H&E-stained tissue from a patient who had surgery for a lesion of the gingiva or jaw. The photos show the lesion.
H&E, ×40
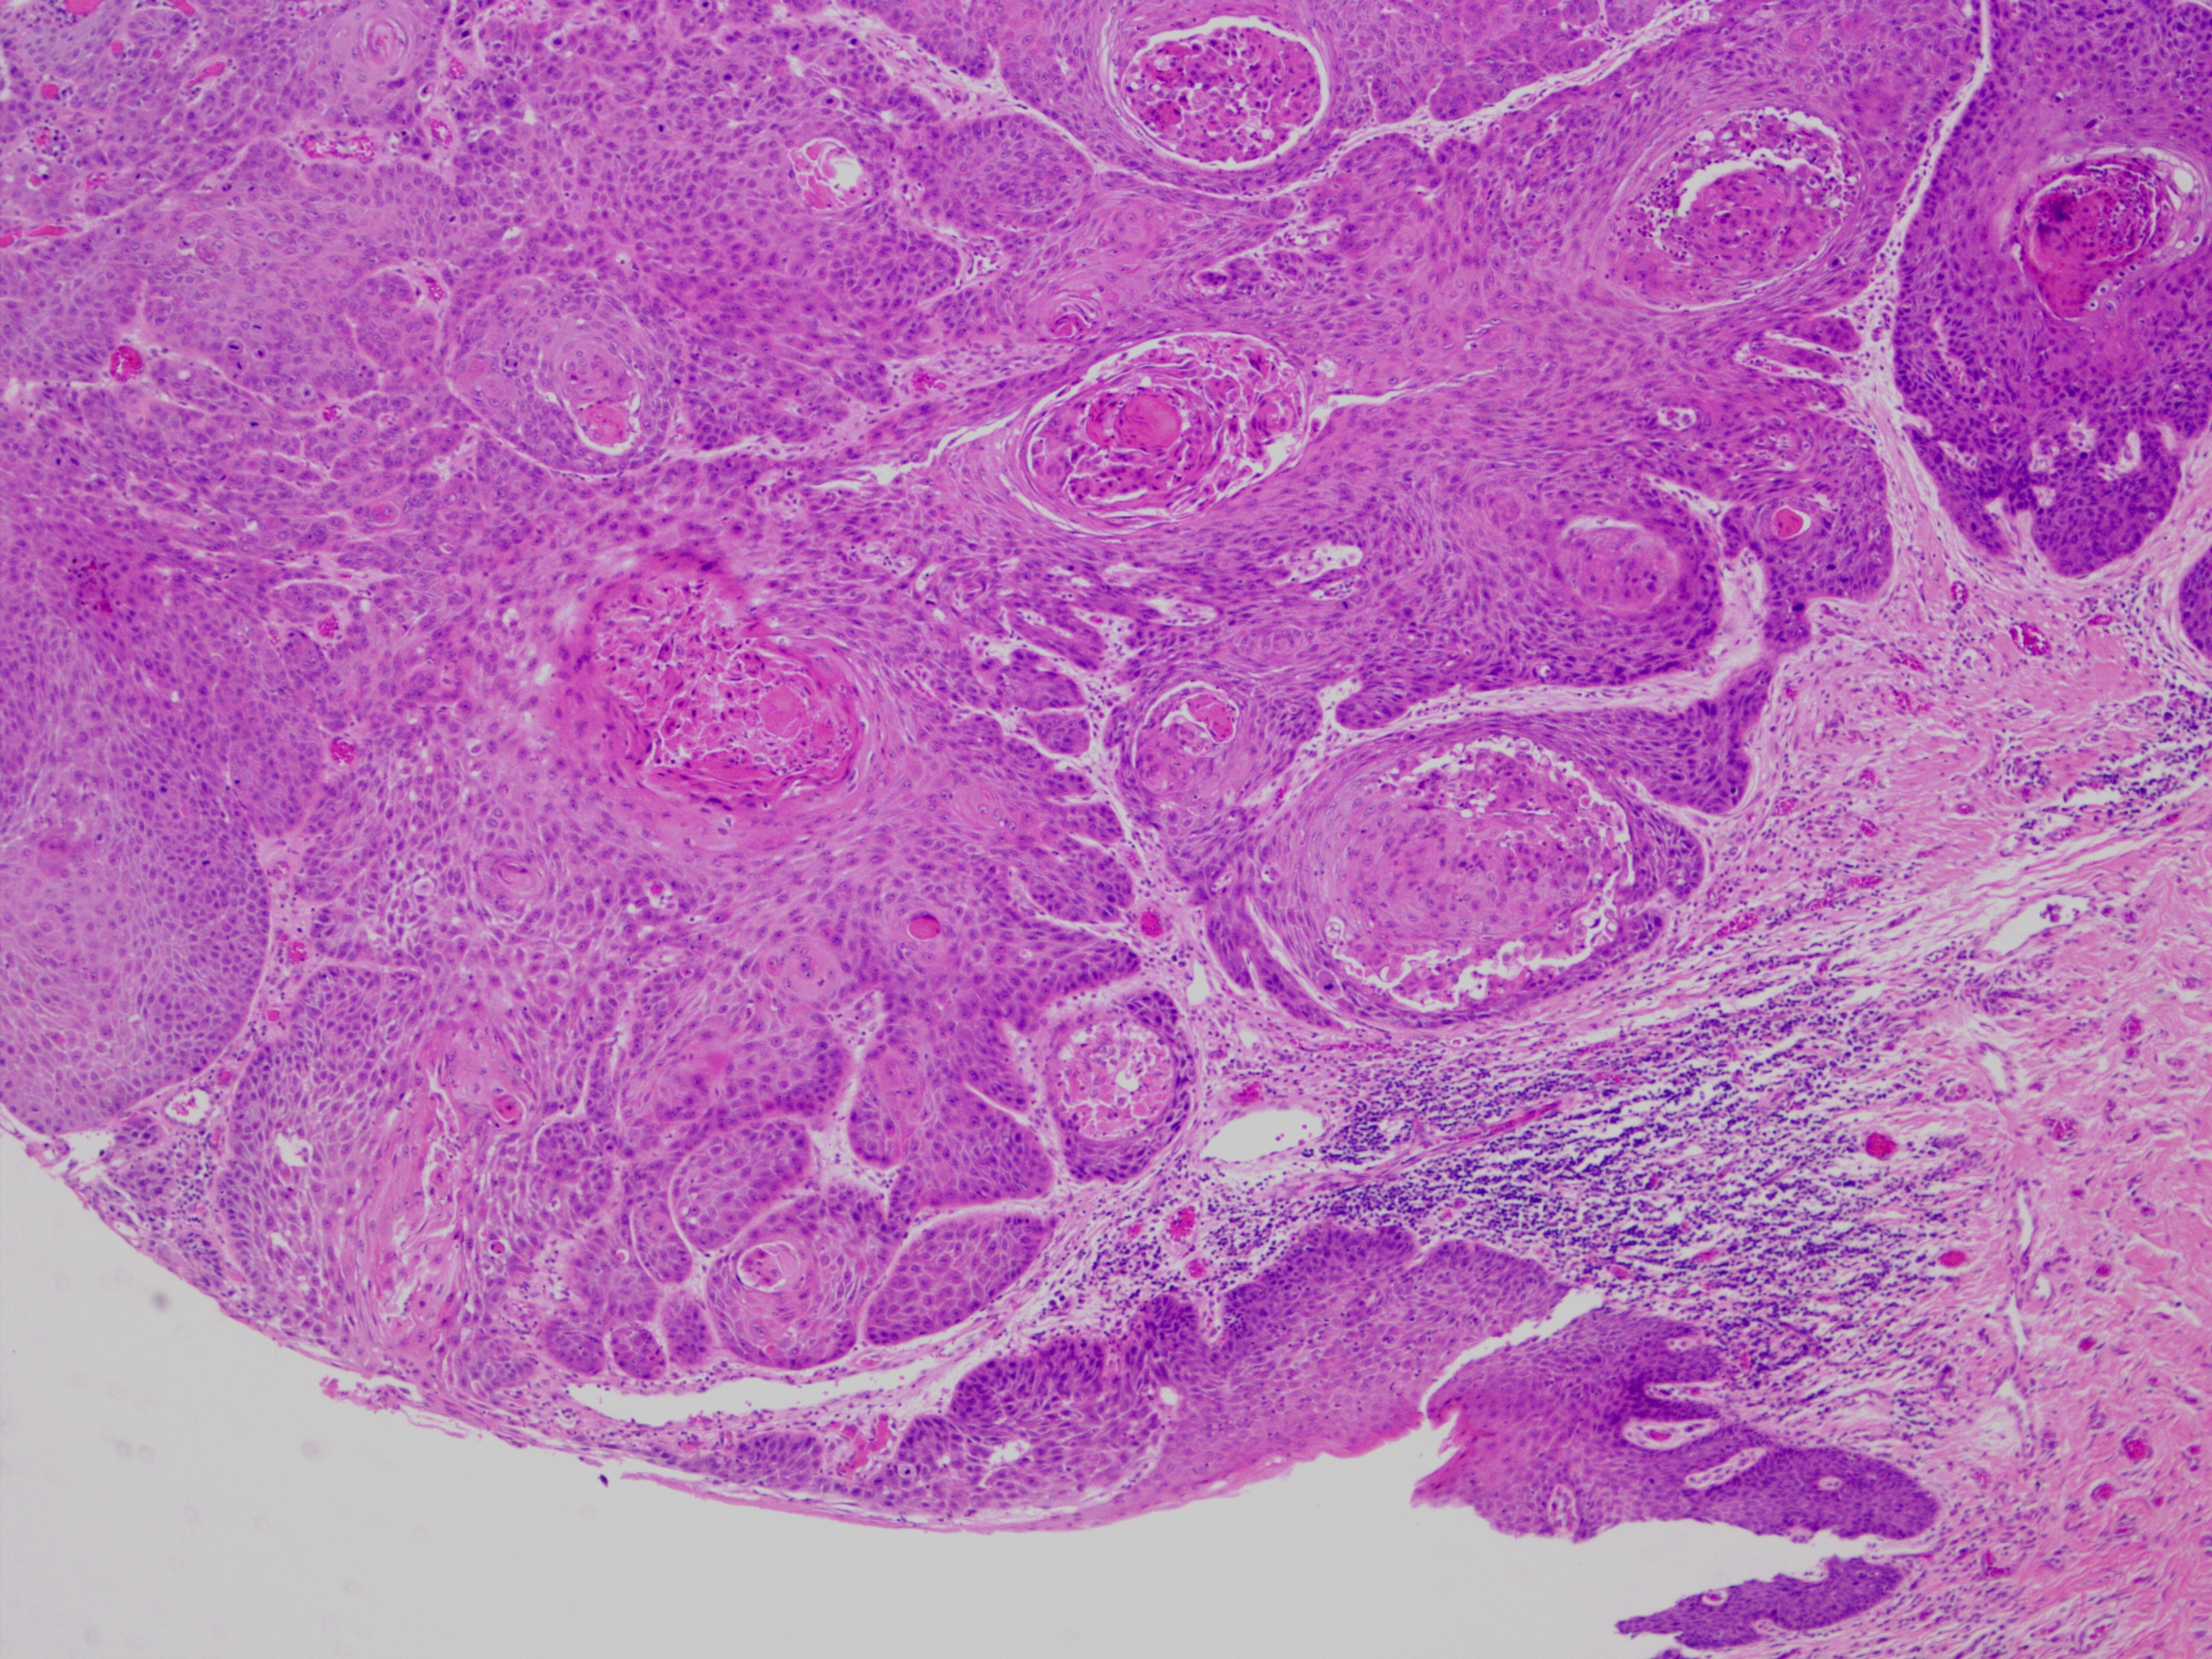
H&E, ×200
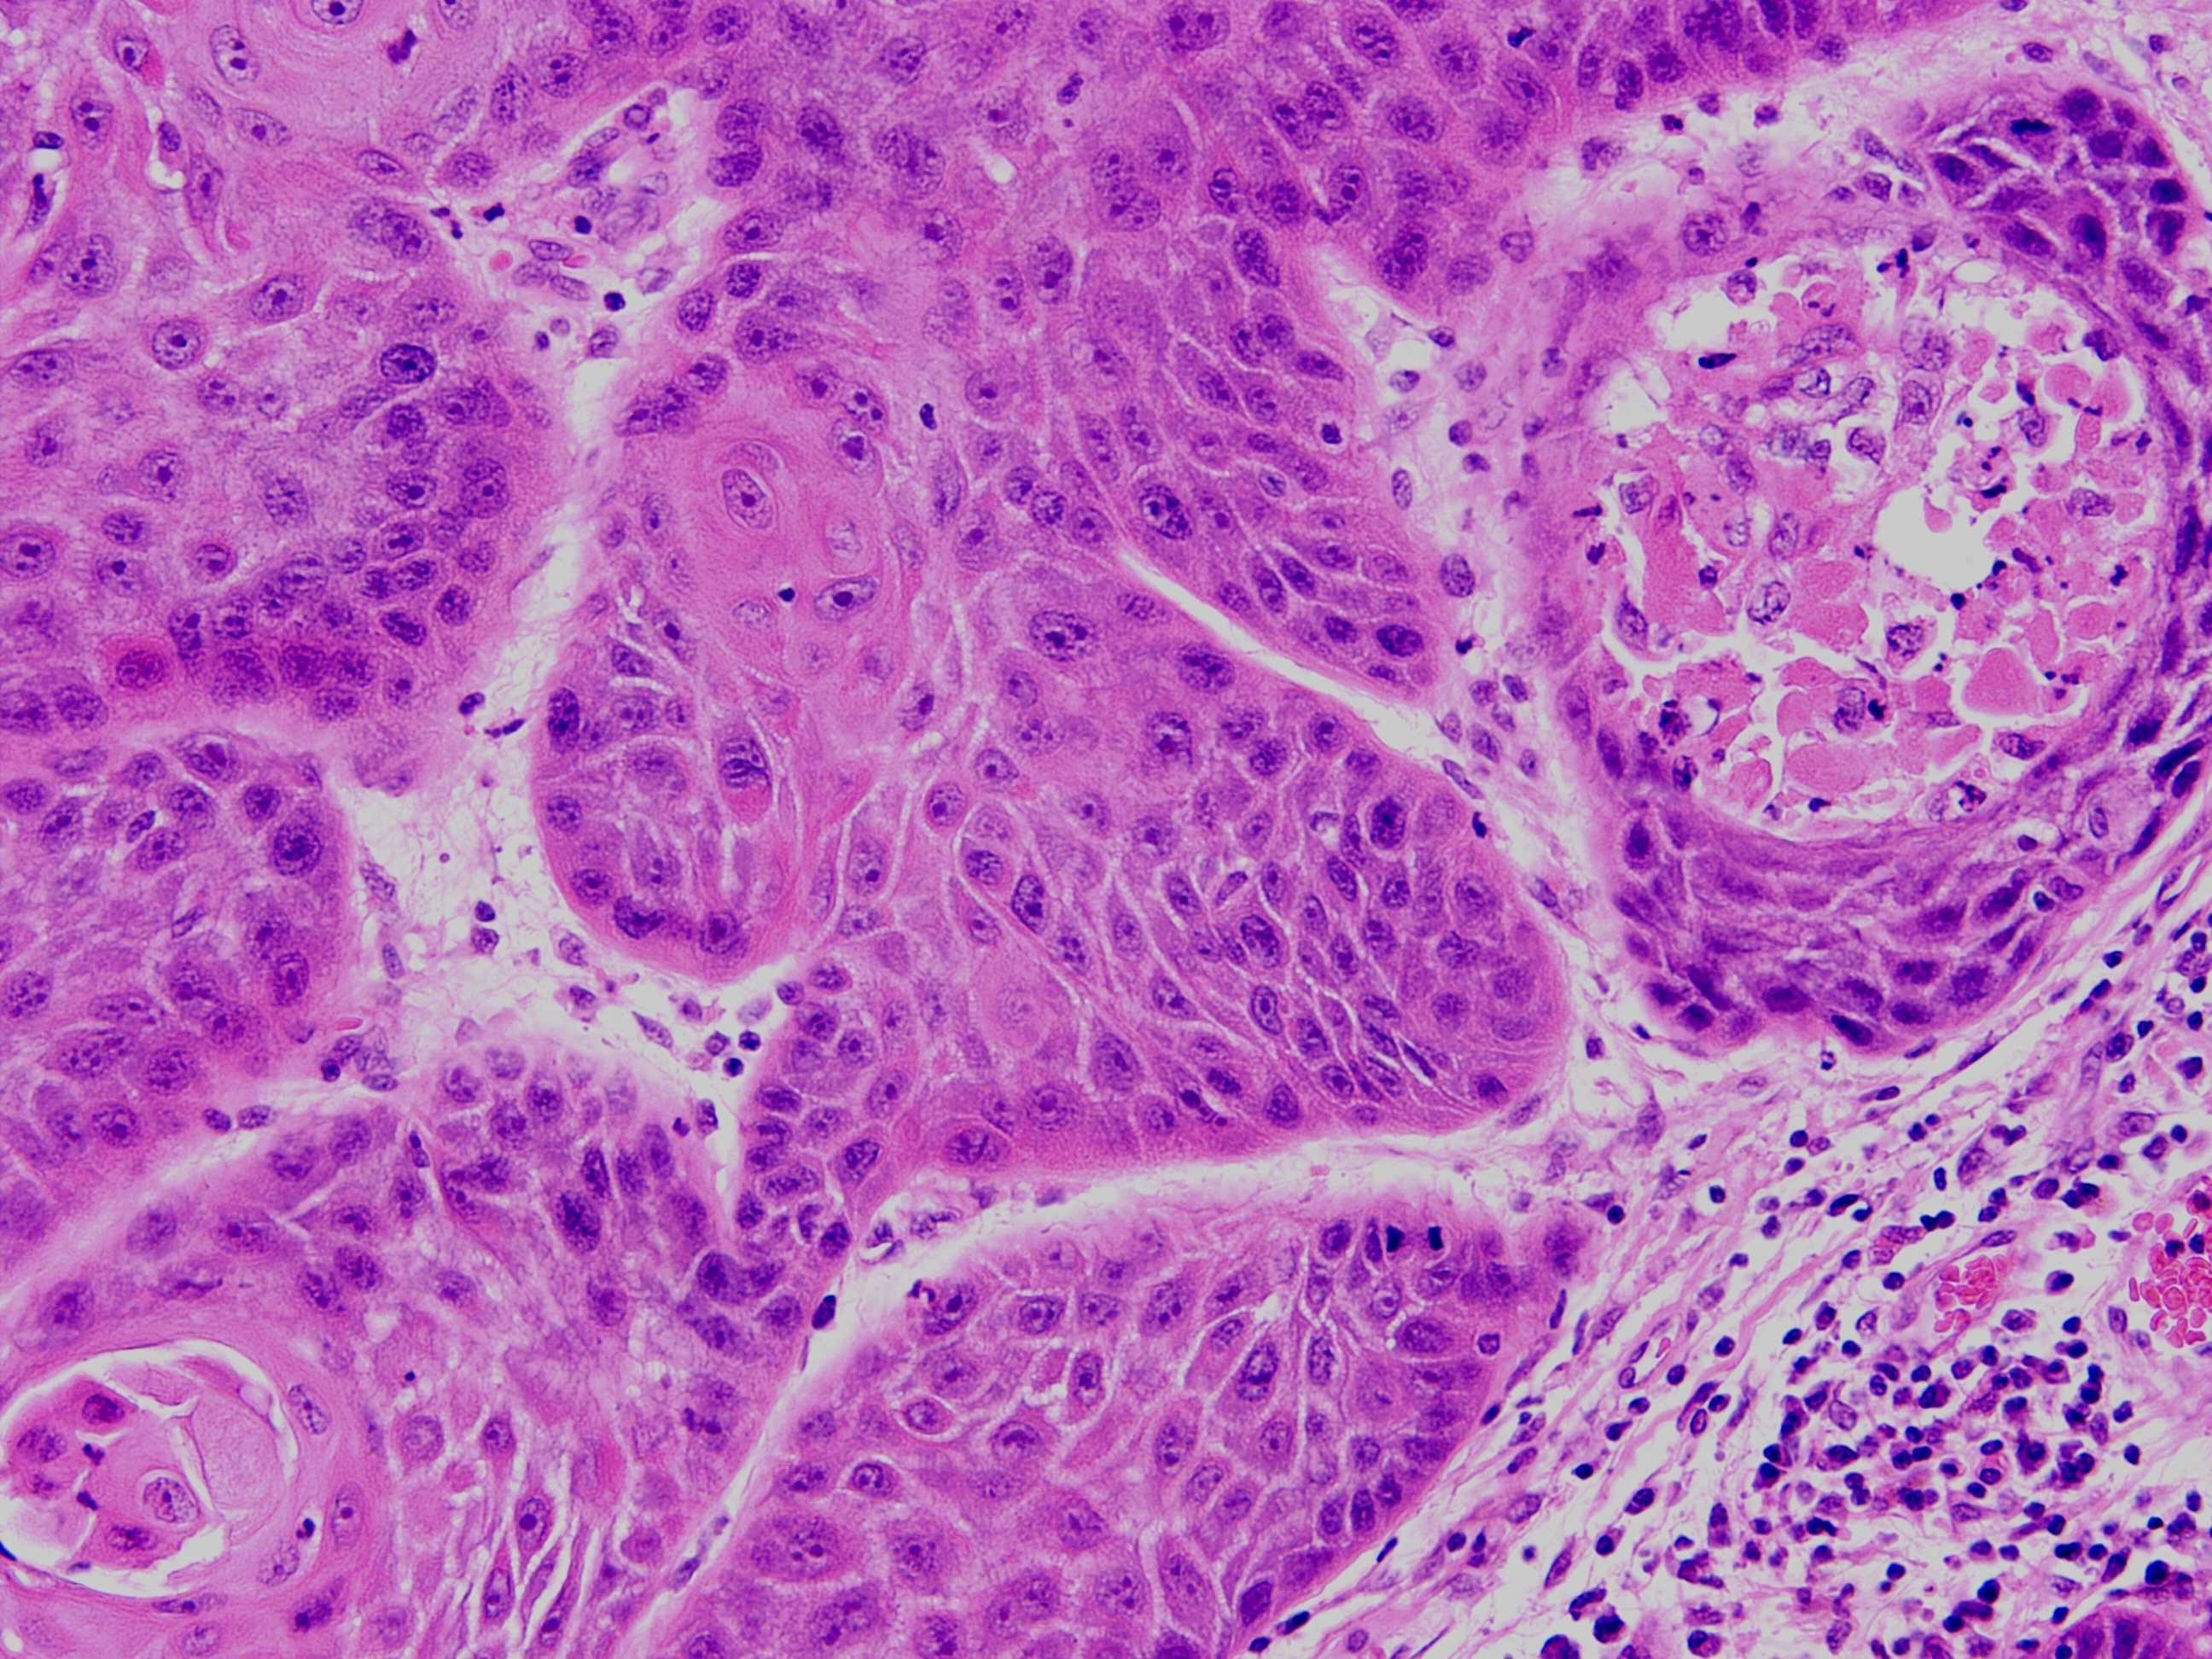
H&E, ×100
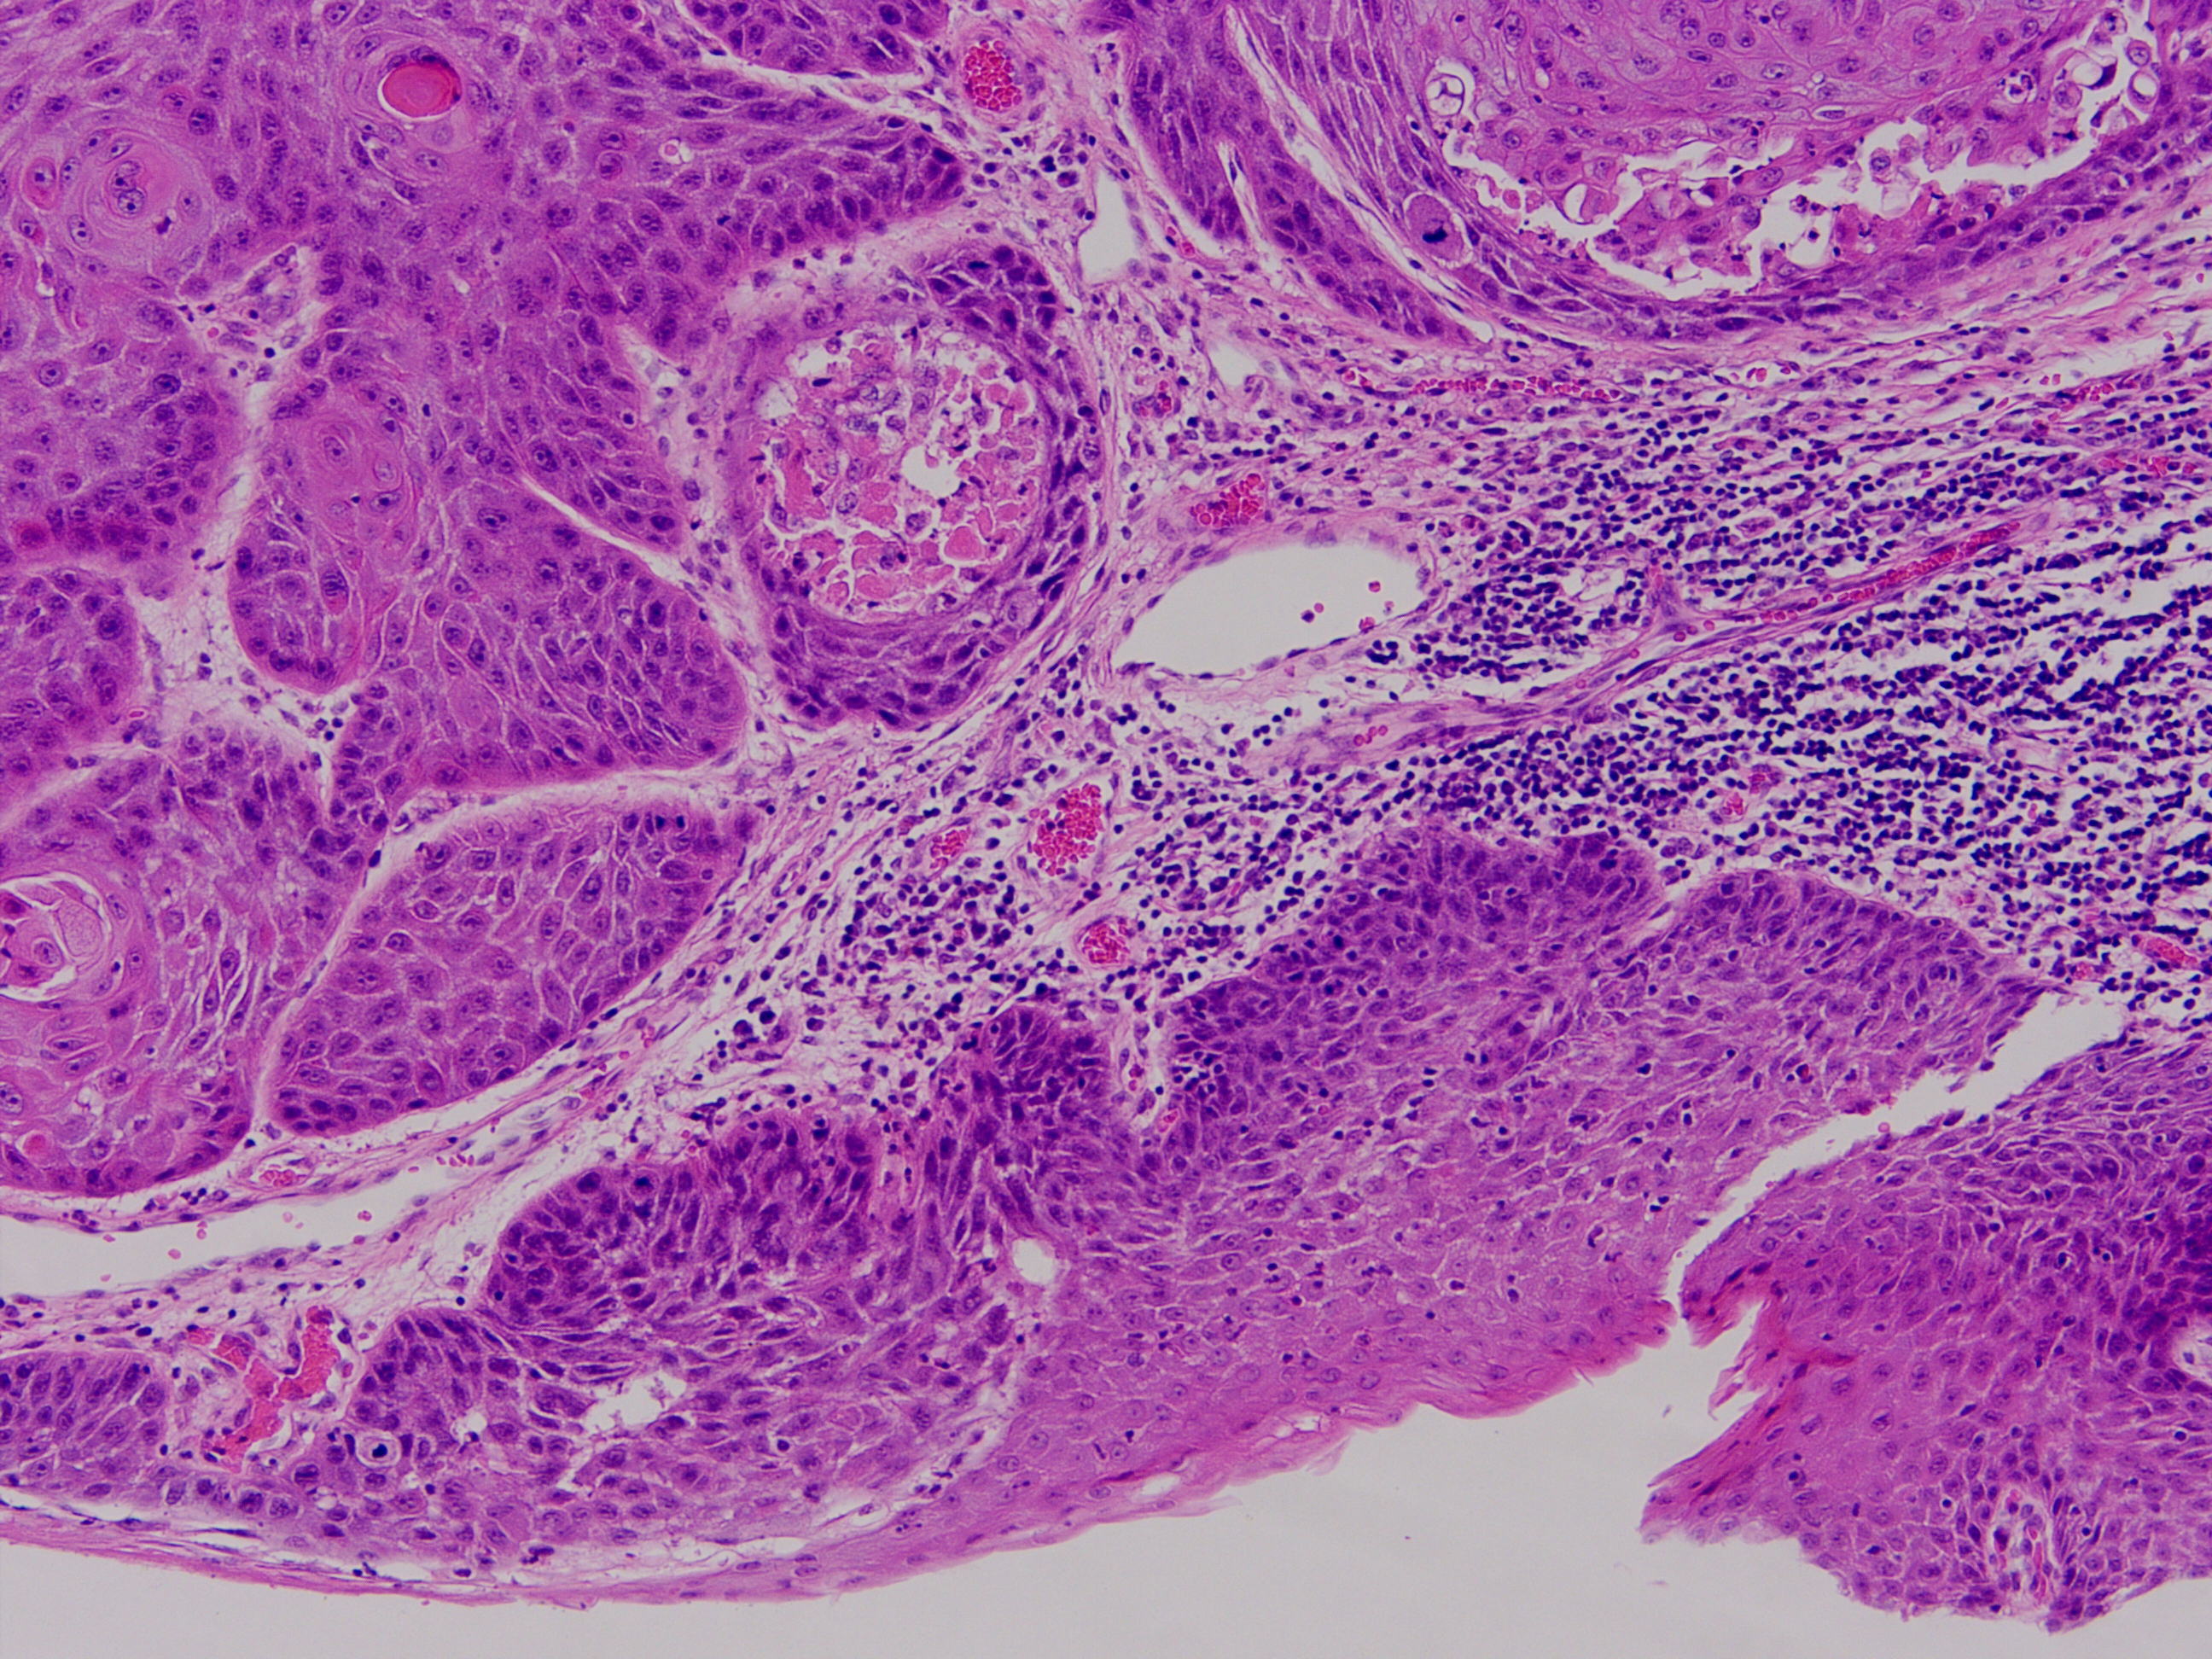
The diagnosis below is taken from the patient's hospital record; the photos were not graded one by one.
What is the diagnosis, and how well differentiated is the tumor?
Moderately differentiated oral squamous cell carcinoma.